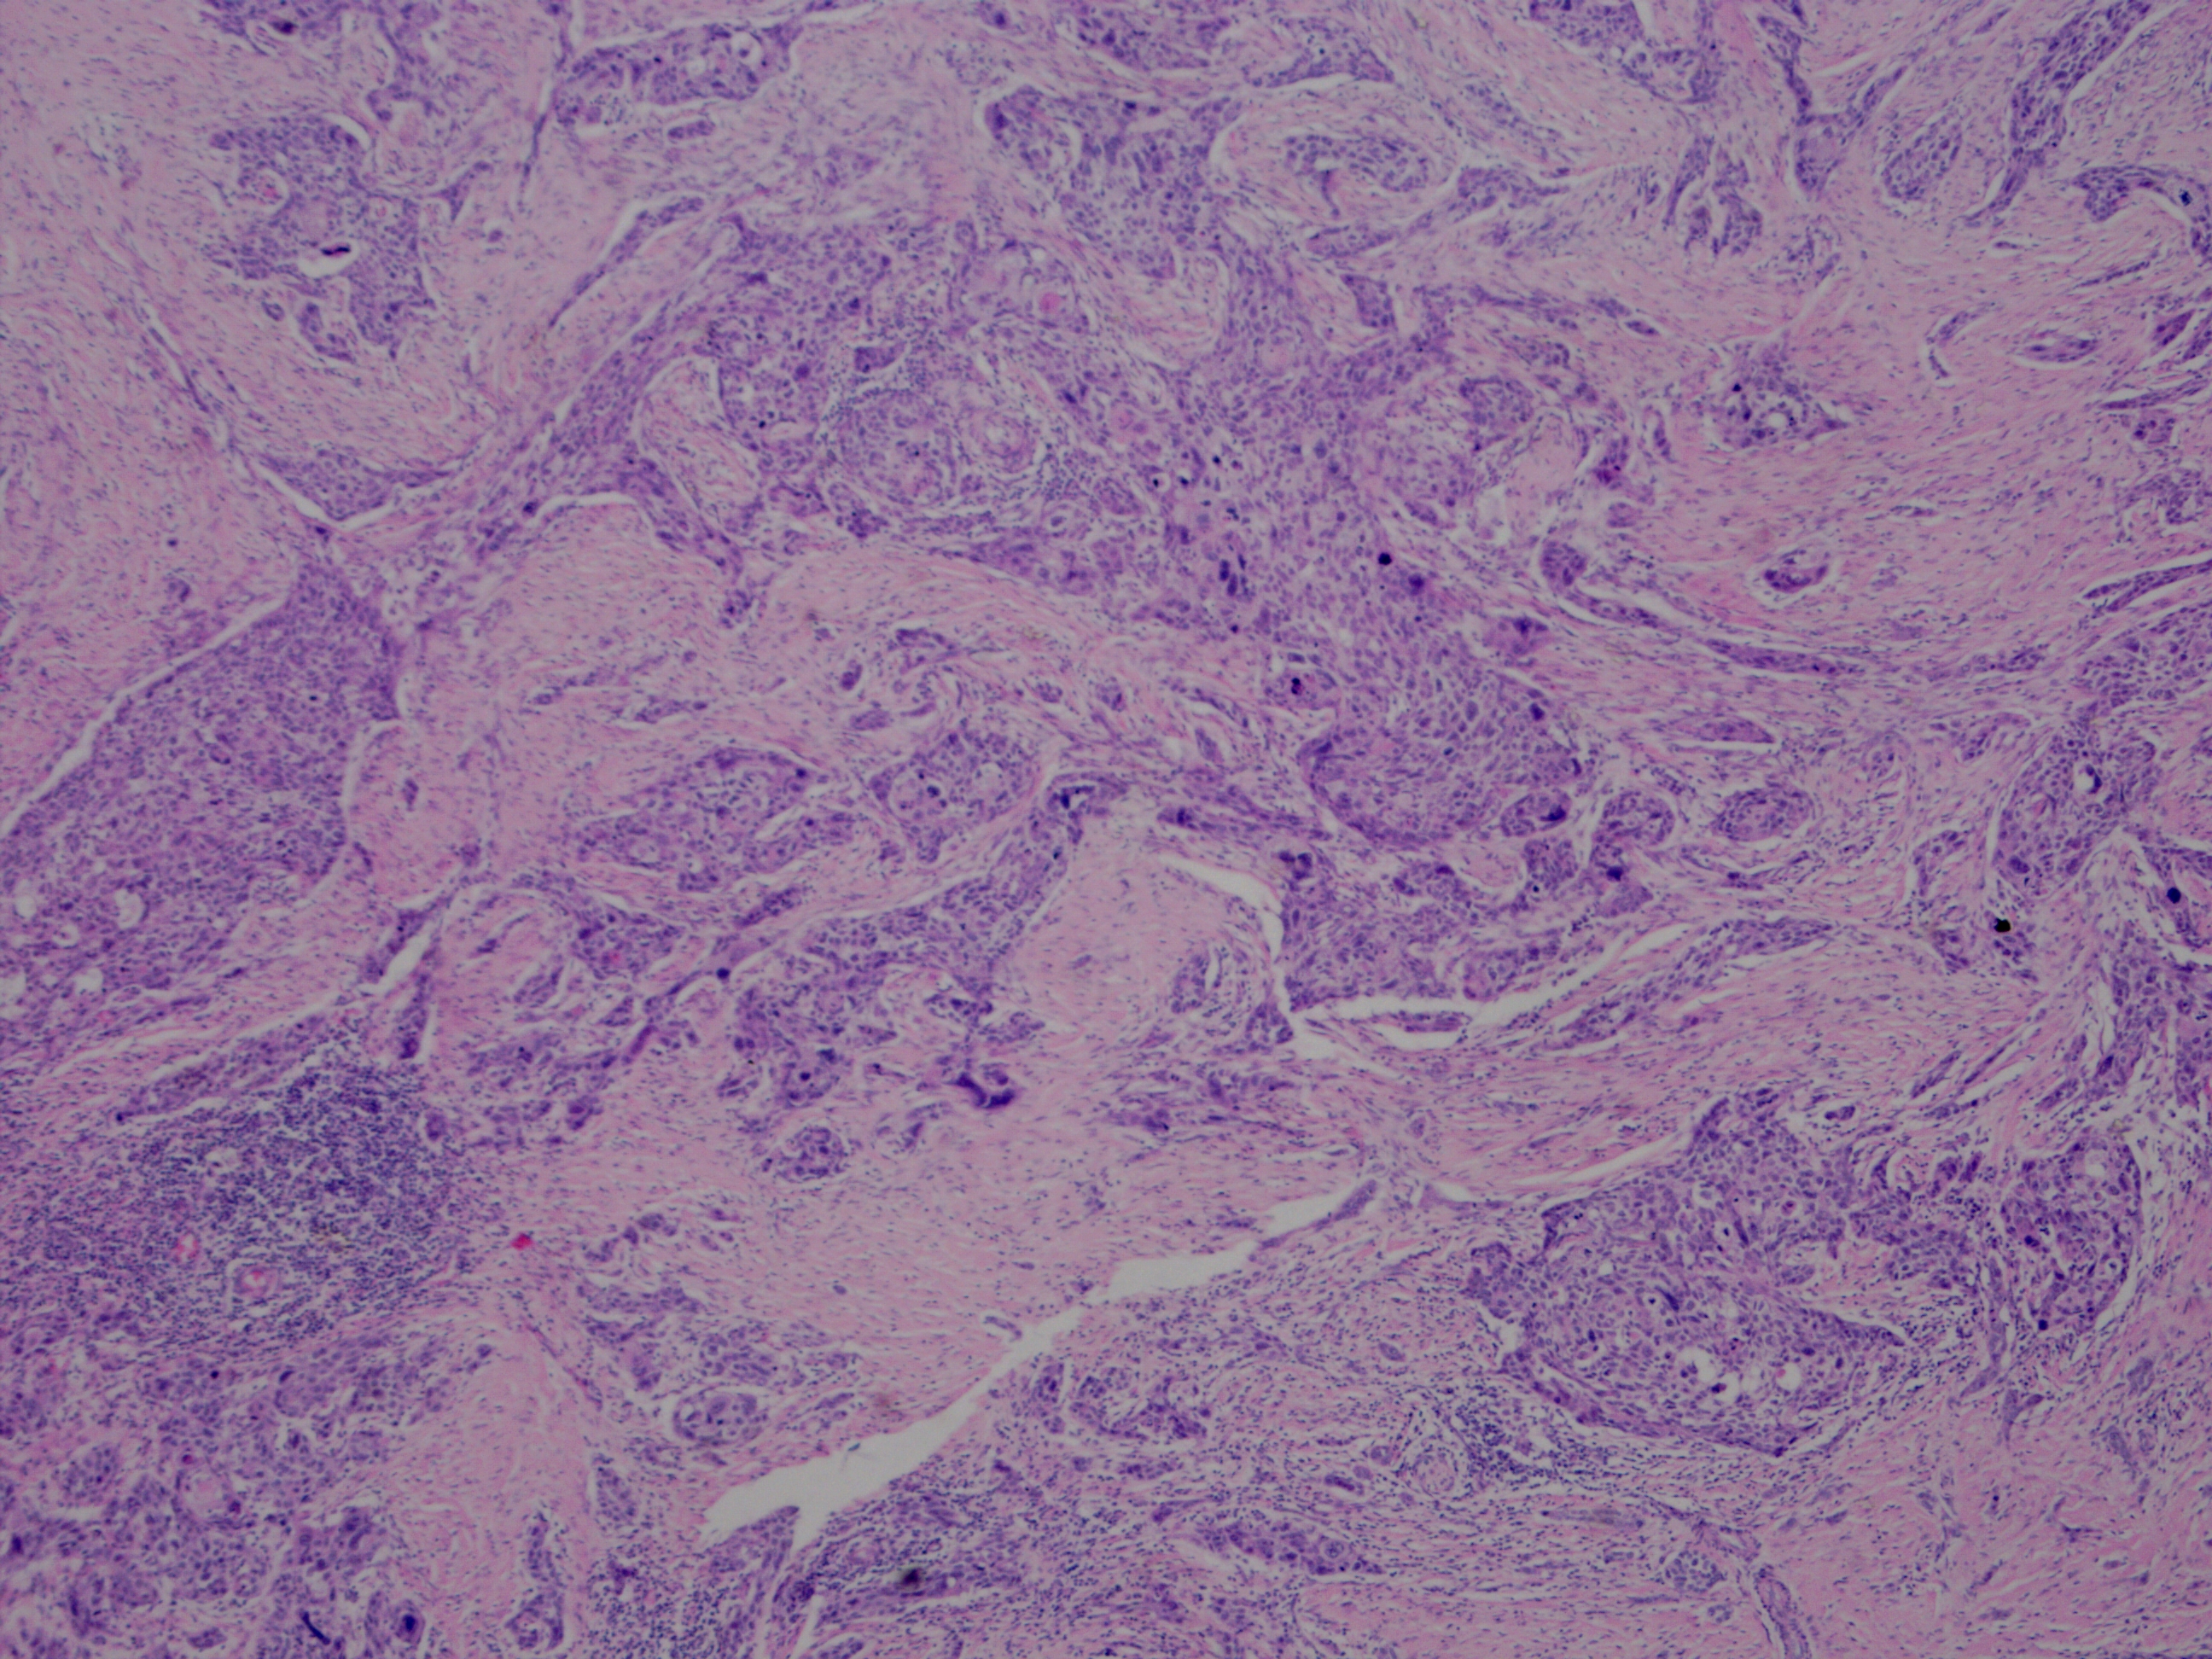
Figure 1. H&E, 4x objective.
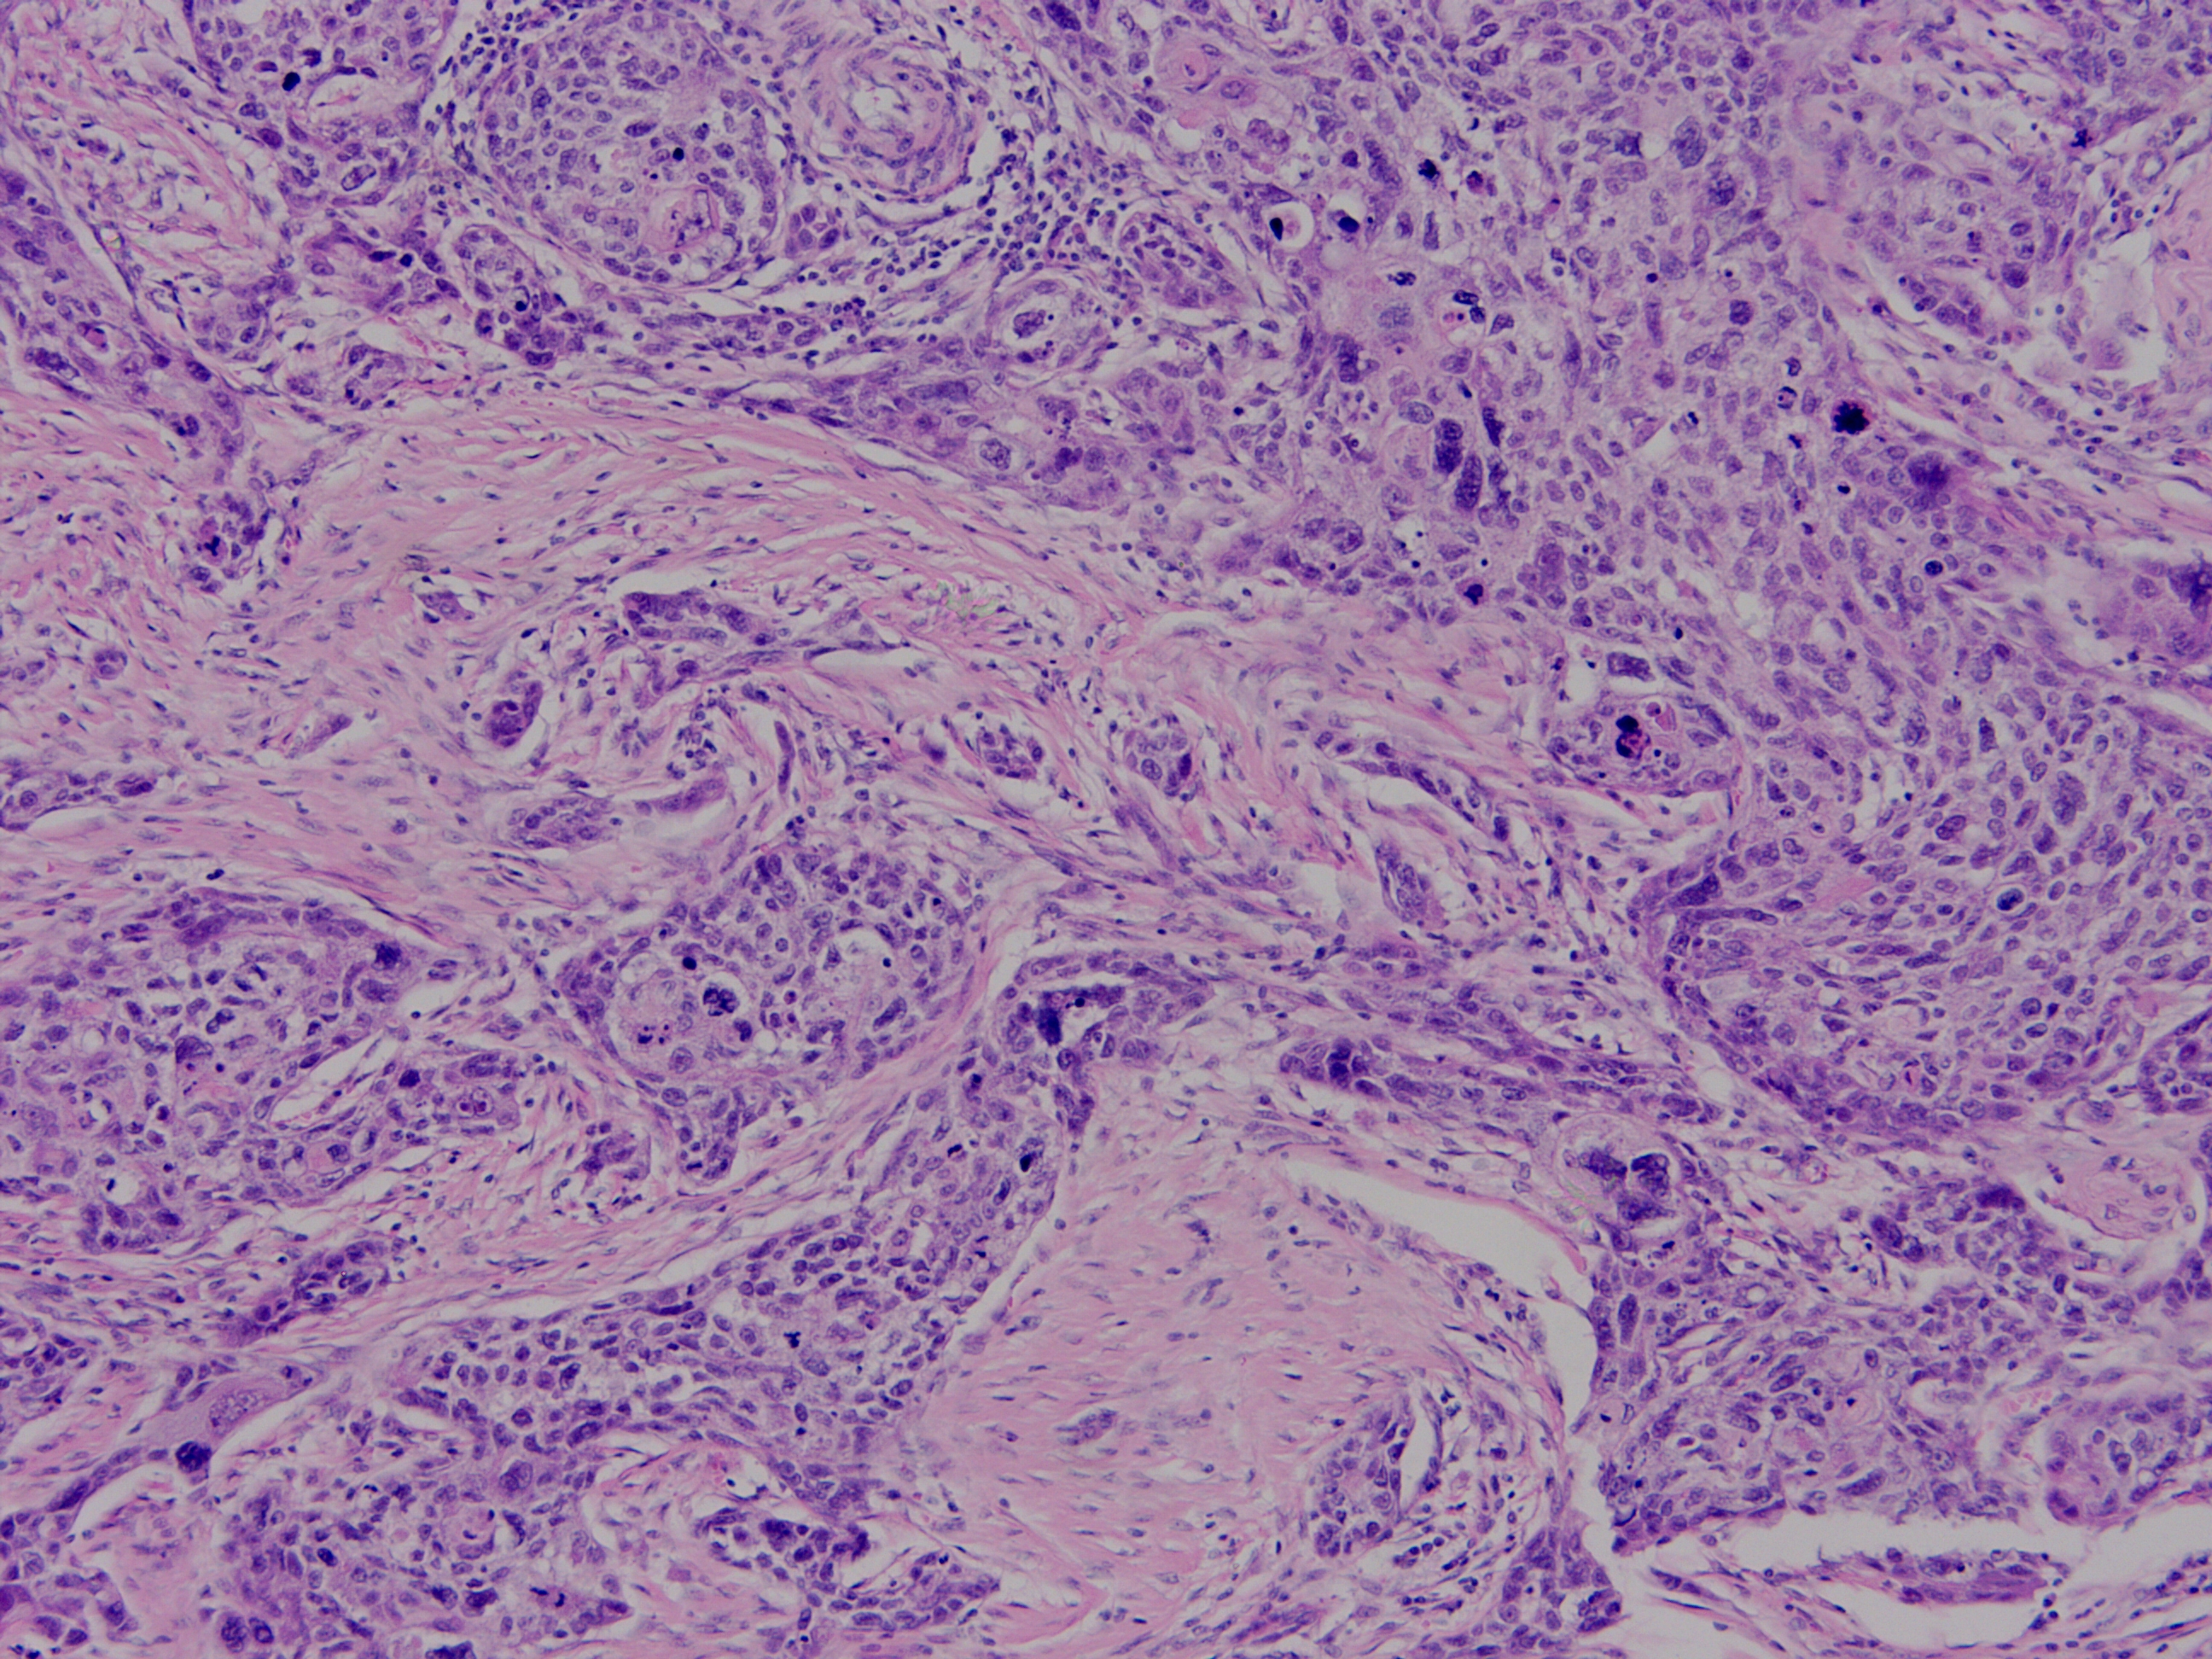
Figure 2. H&E, 10x objective.
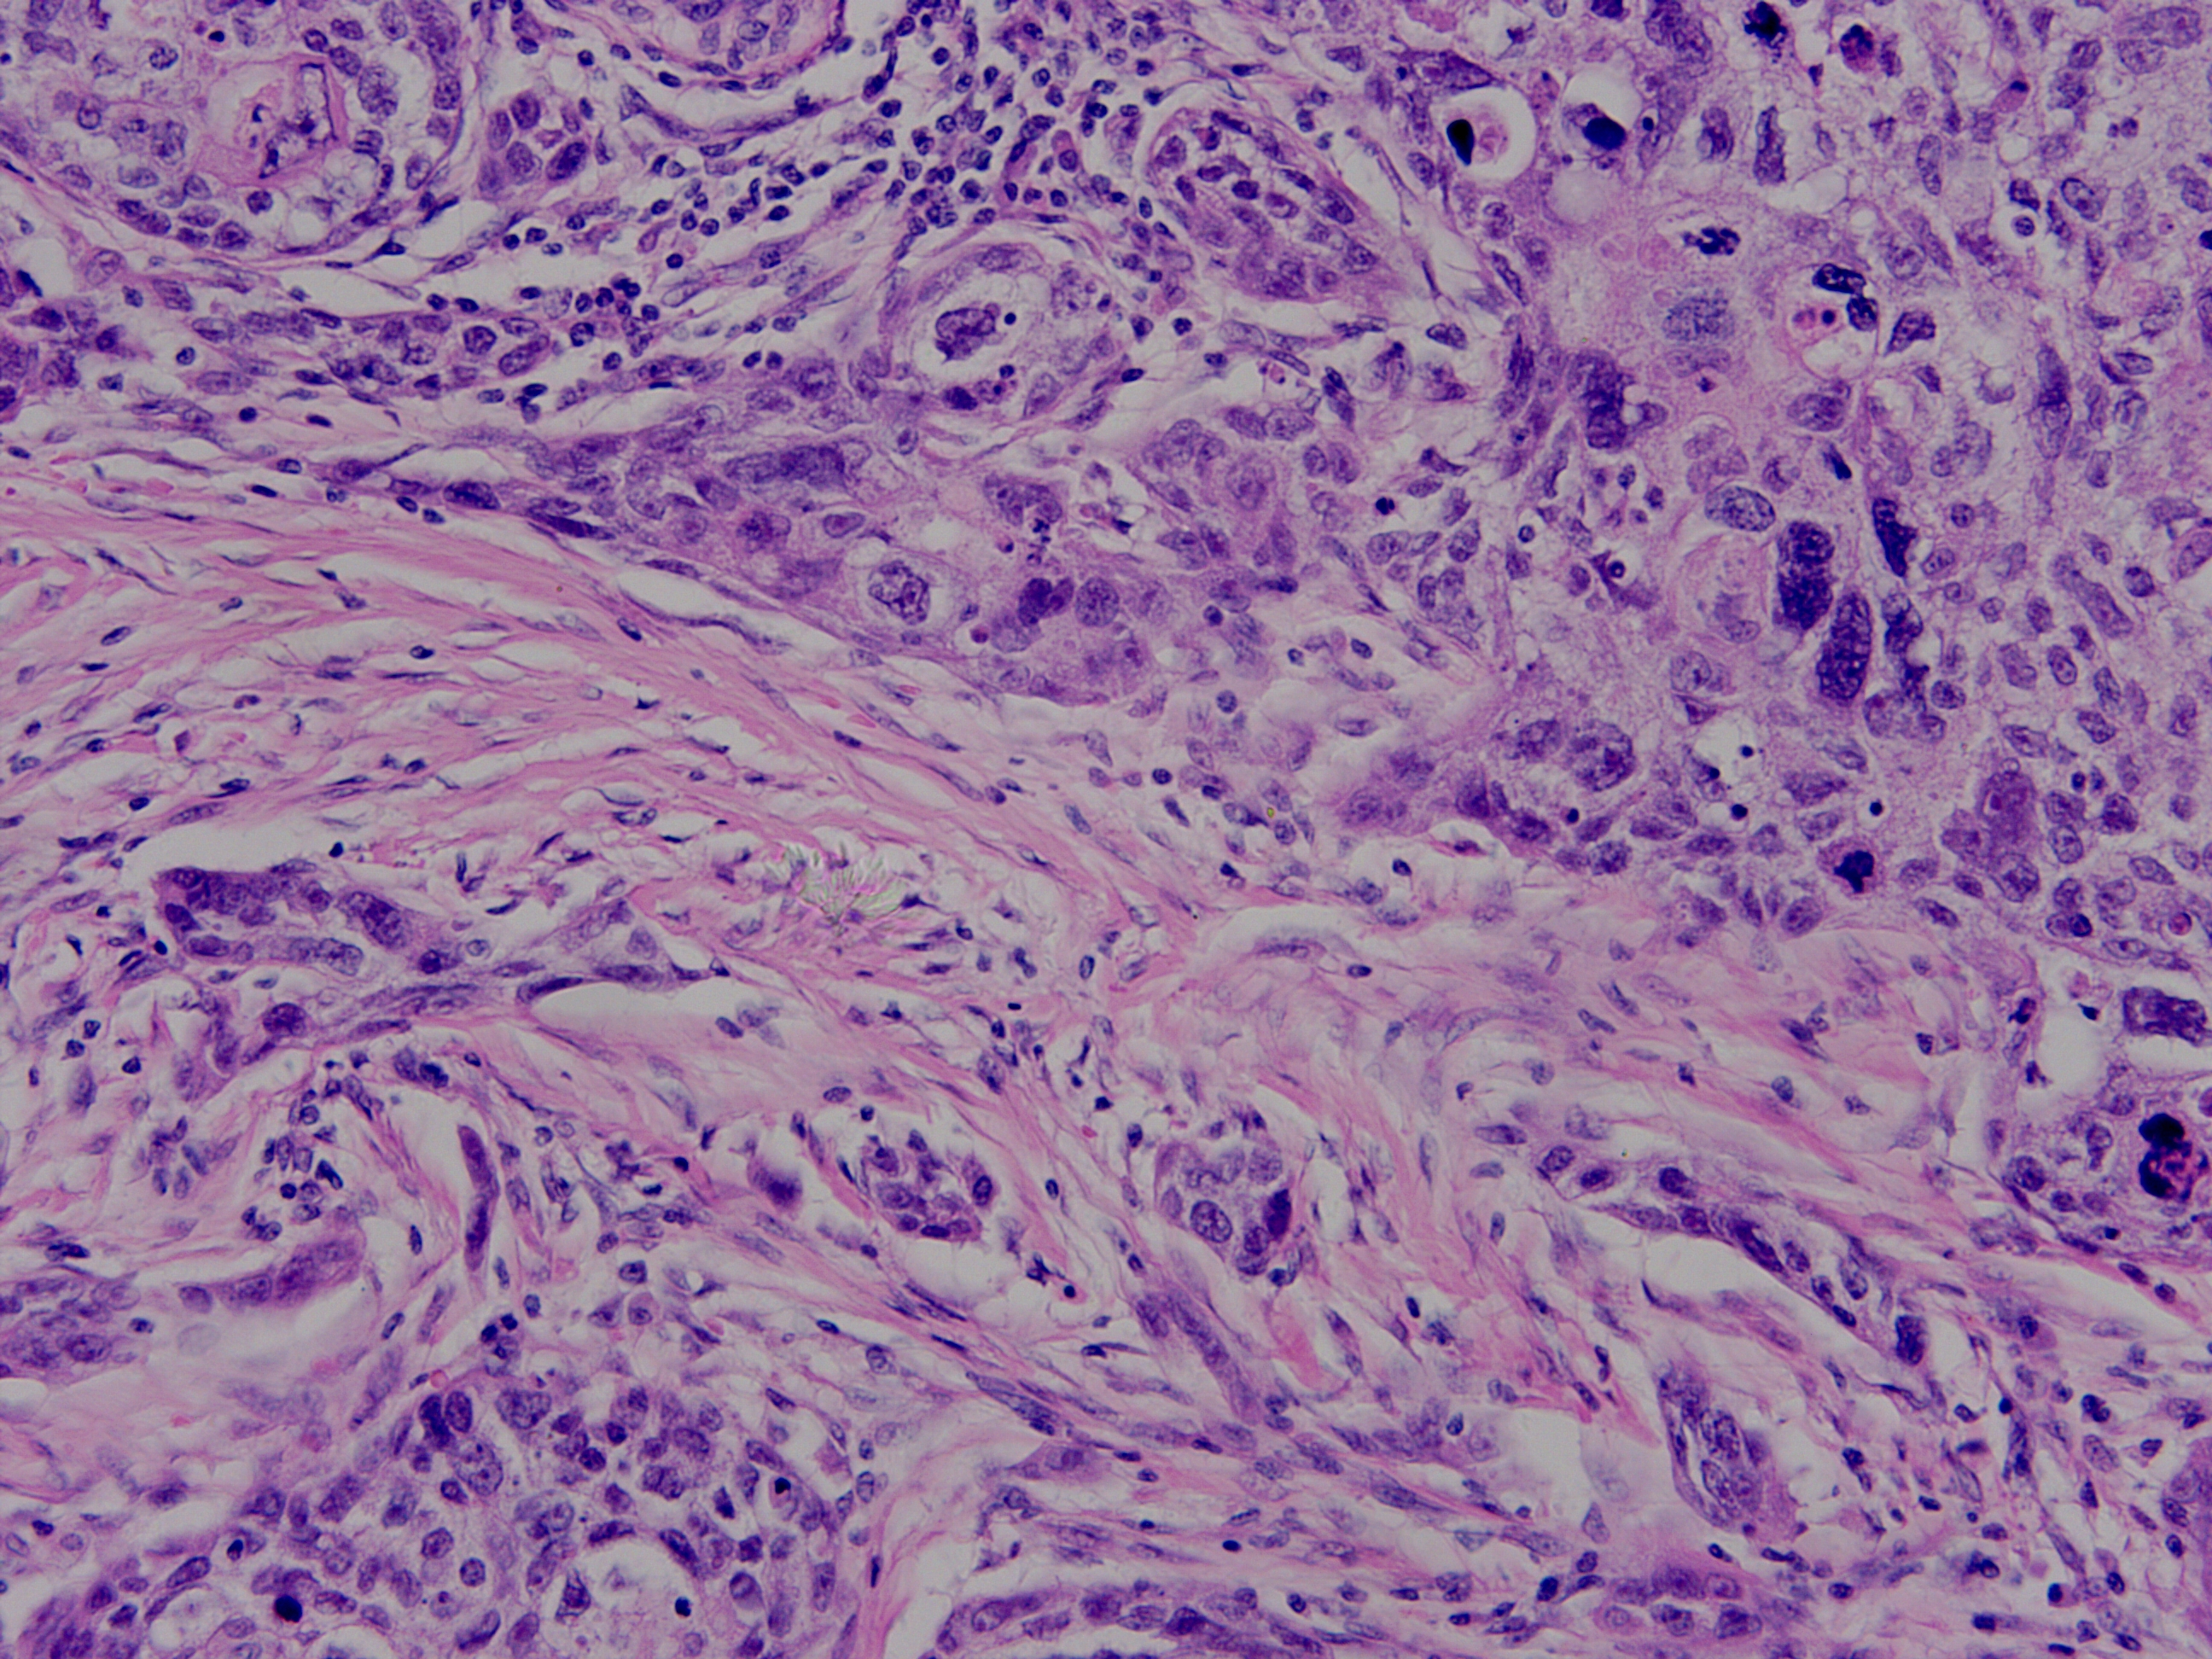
Figure 3. H&E, 20x objective.
Formalin-fixed, paraffin-embedded tissue from the tongue, stained with H&E; three views of one area from the center of the lesion.
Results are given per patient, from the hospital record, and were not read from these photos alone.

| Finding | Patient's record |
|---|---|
| Diagnosis | oral squamous cell carcinoma |
| Differentiation | poorly differentiated |
| Perineural invasion (PNI) | present |
| Vascular invasion | not recorded |
| Metastasis to head and neck lymph nodes | present |
| Surgical margin | negative |